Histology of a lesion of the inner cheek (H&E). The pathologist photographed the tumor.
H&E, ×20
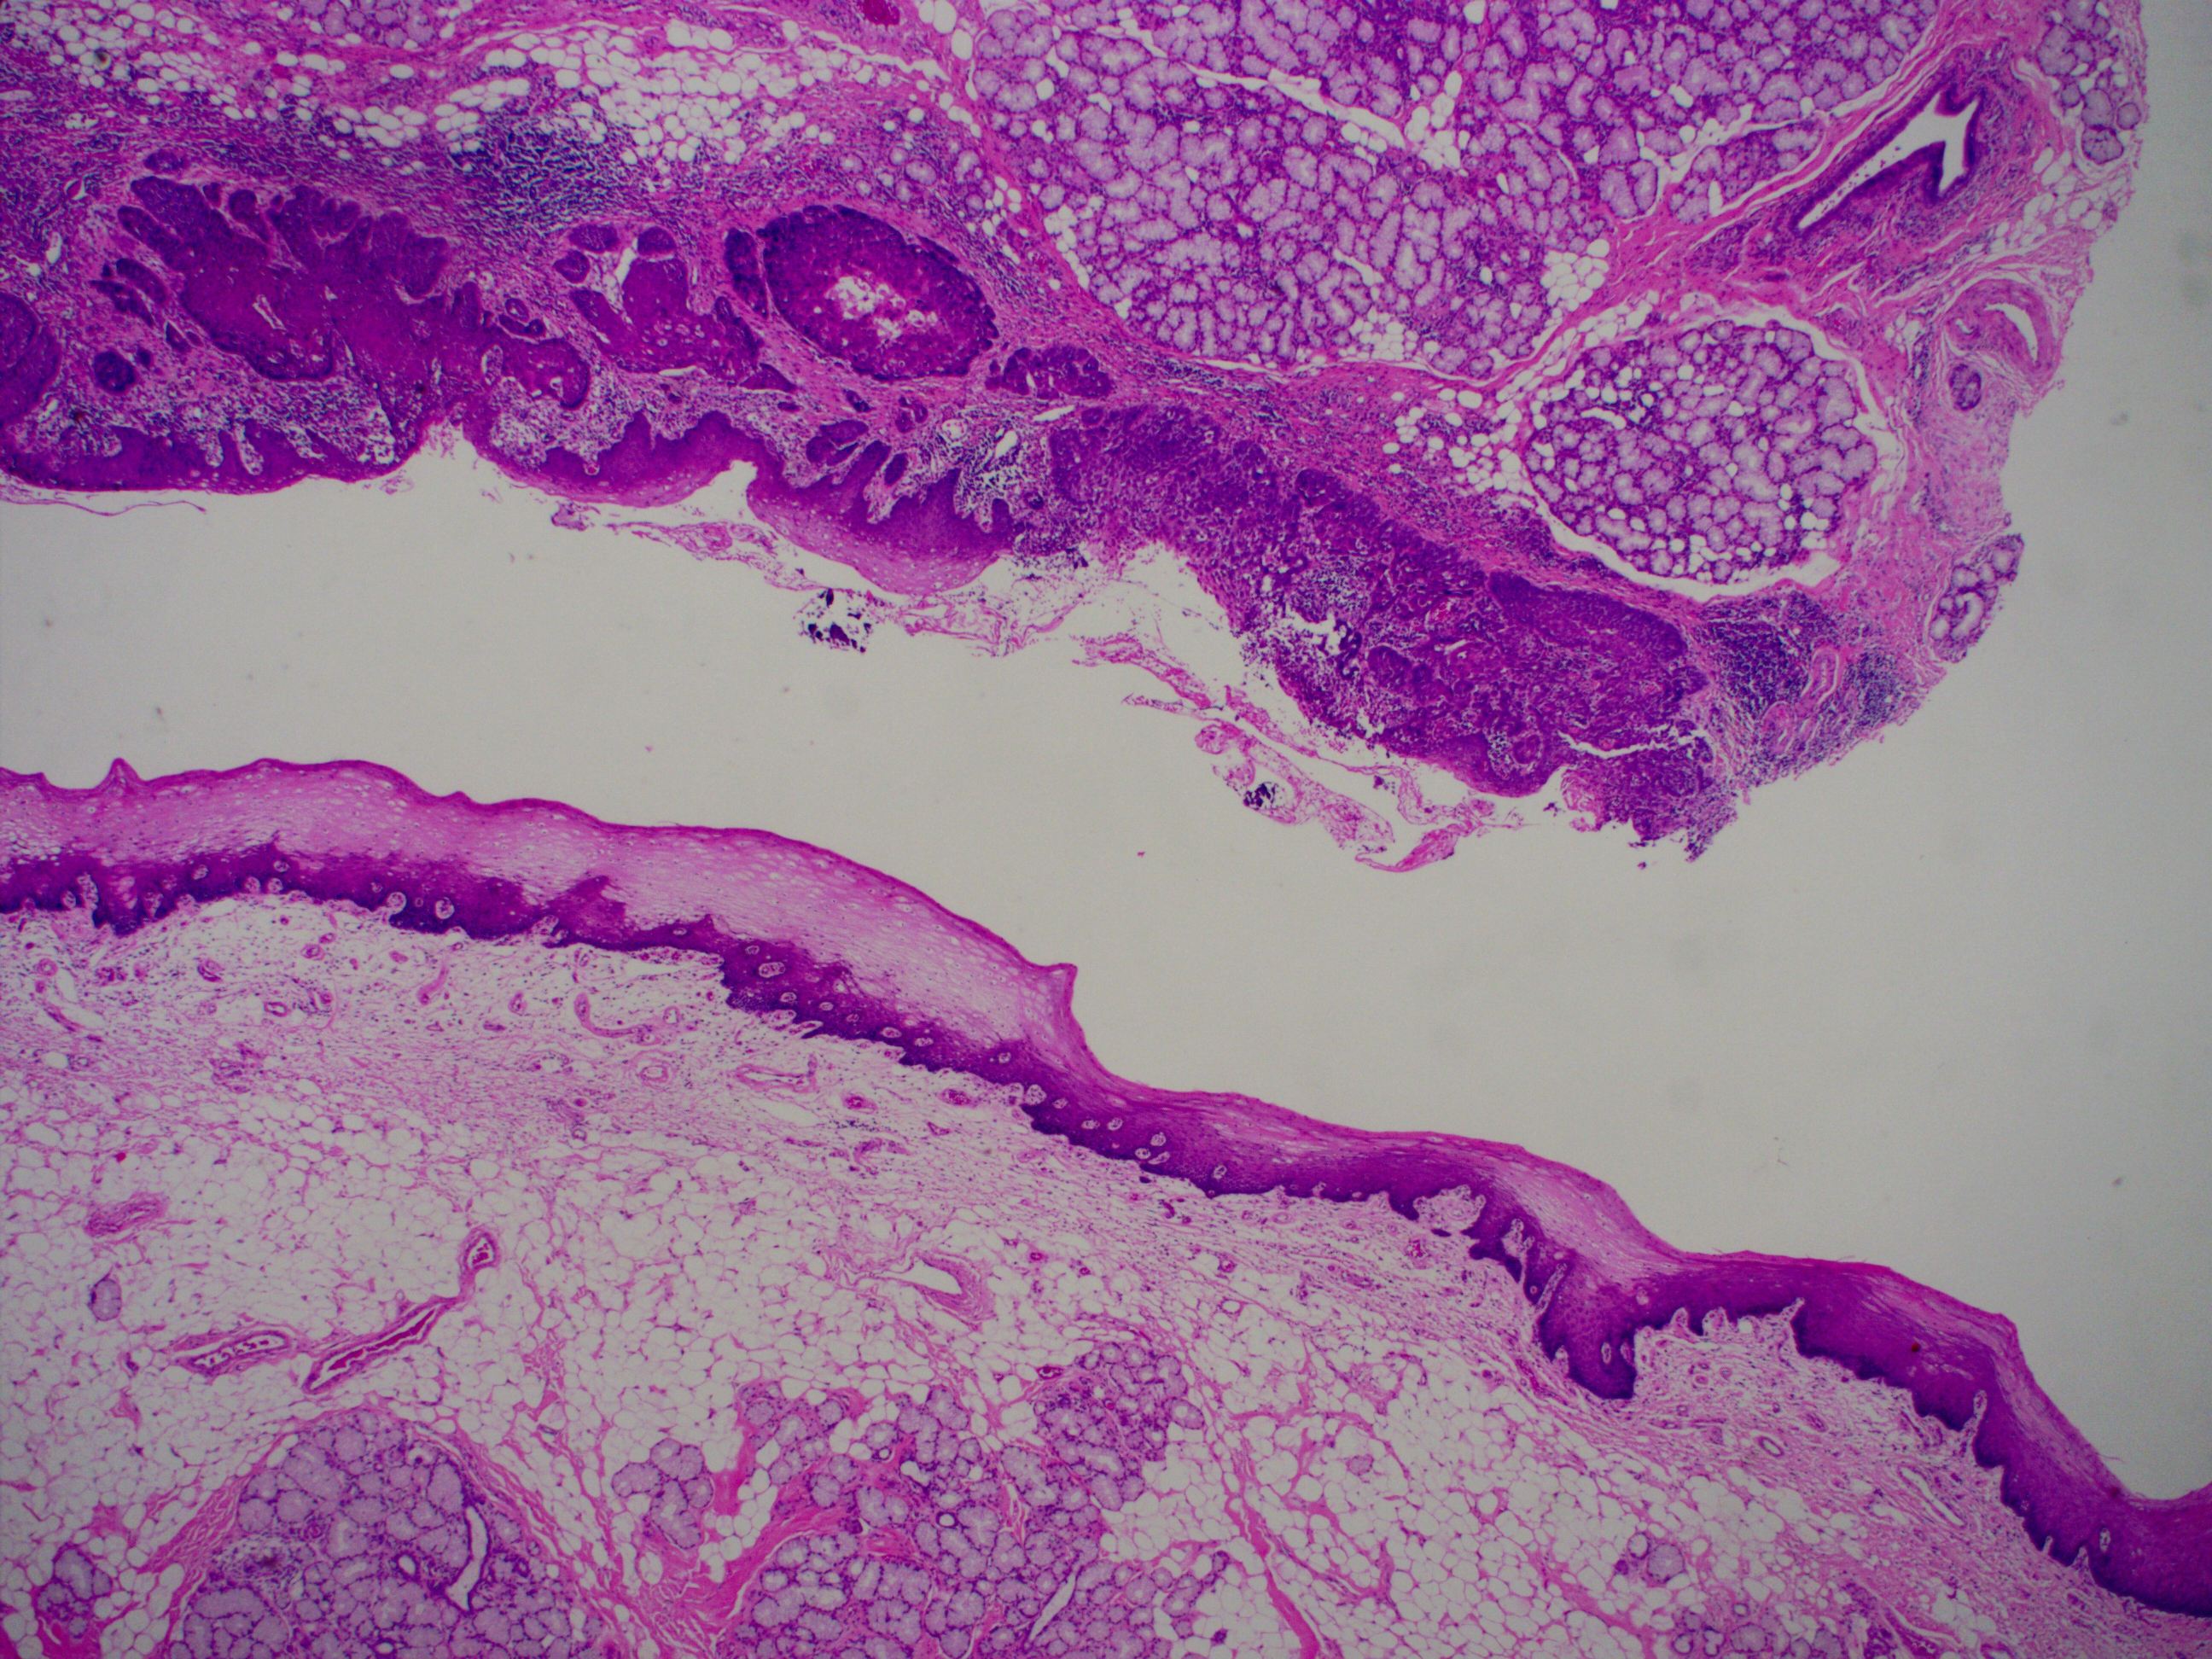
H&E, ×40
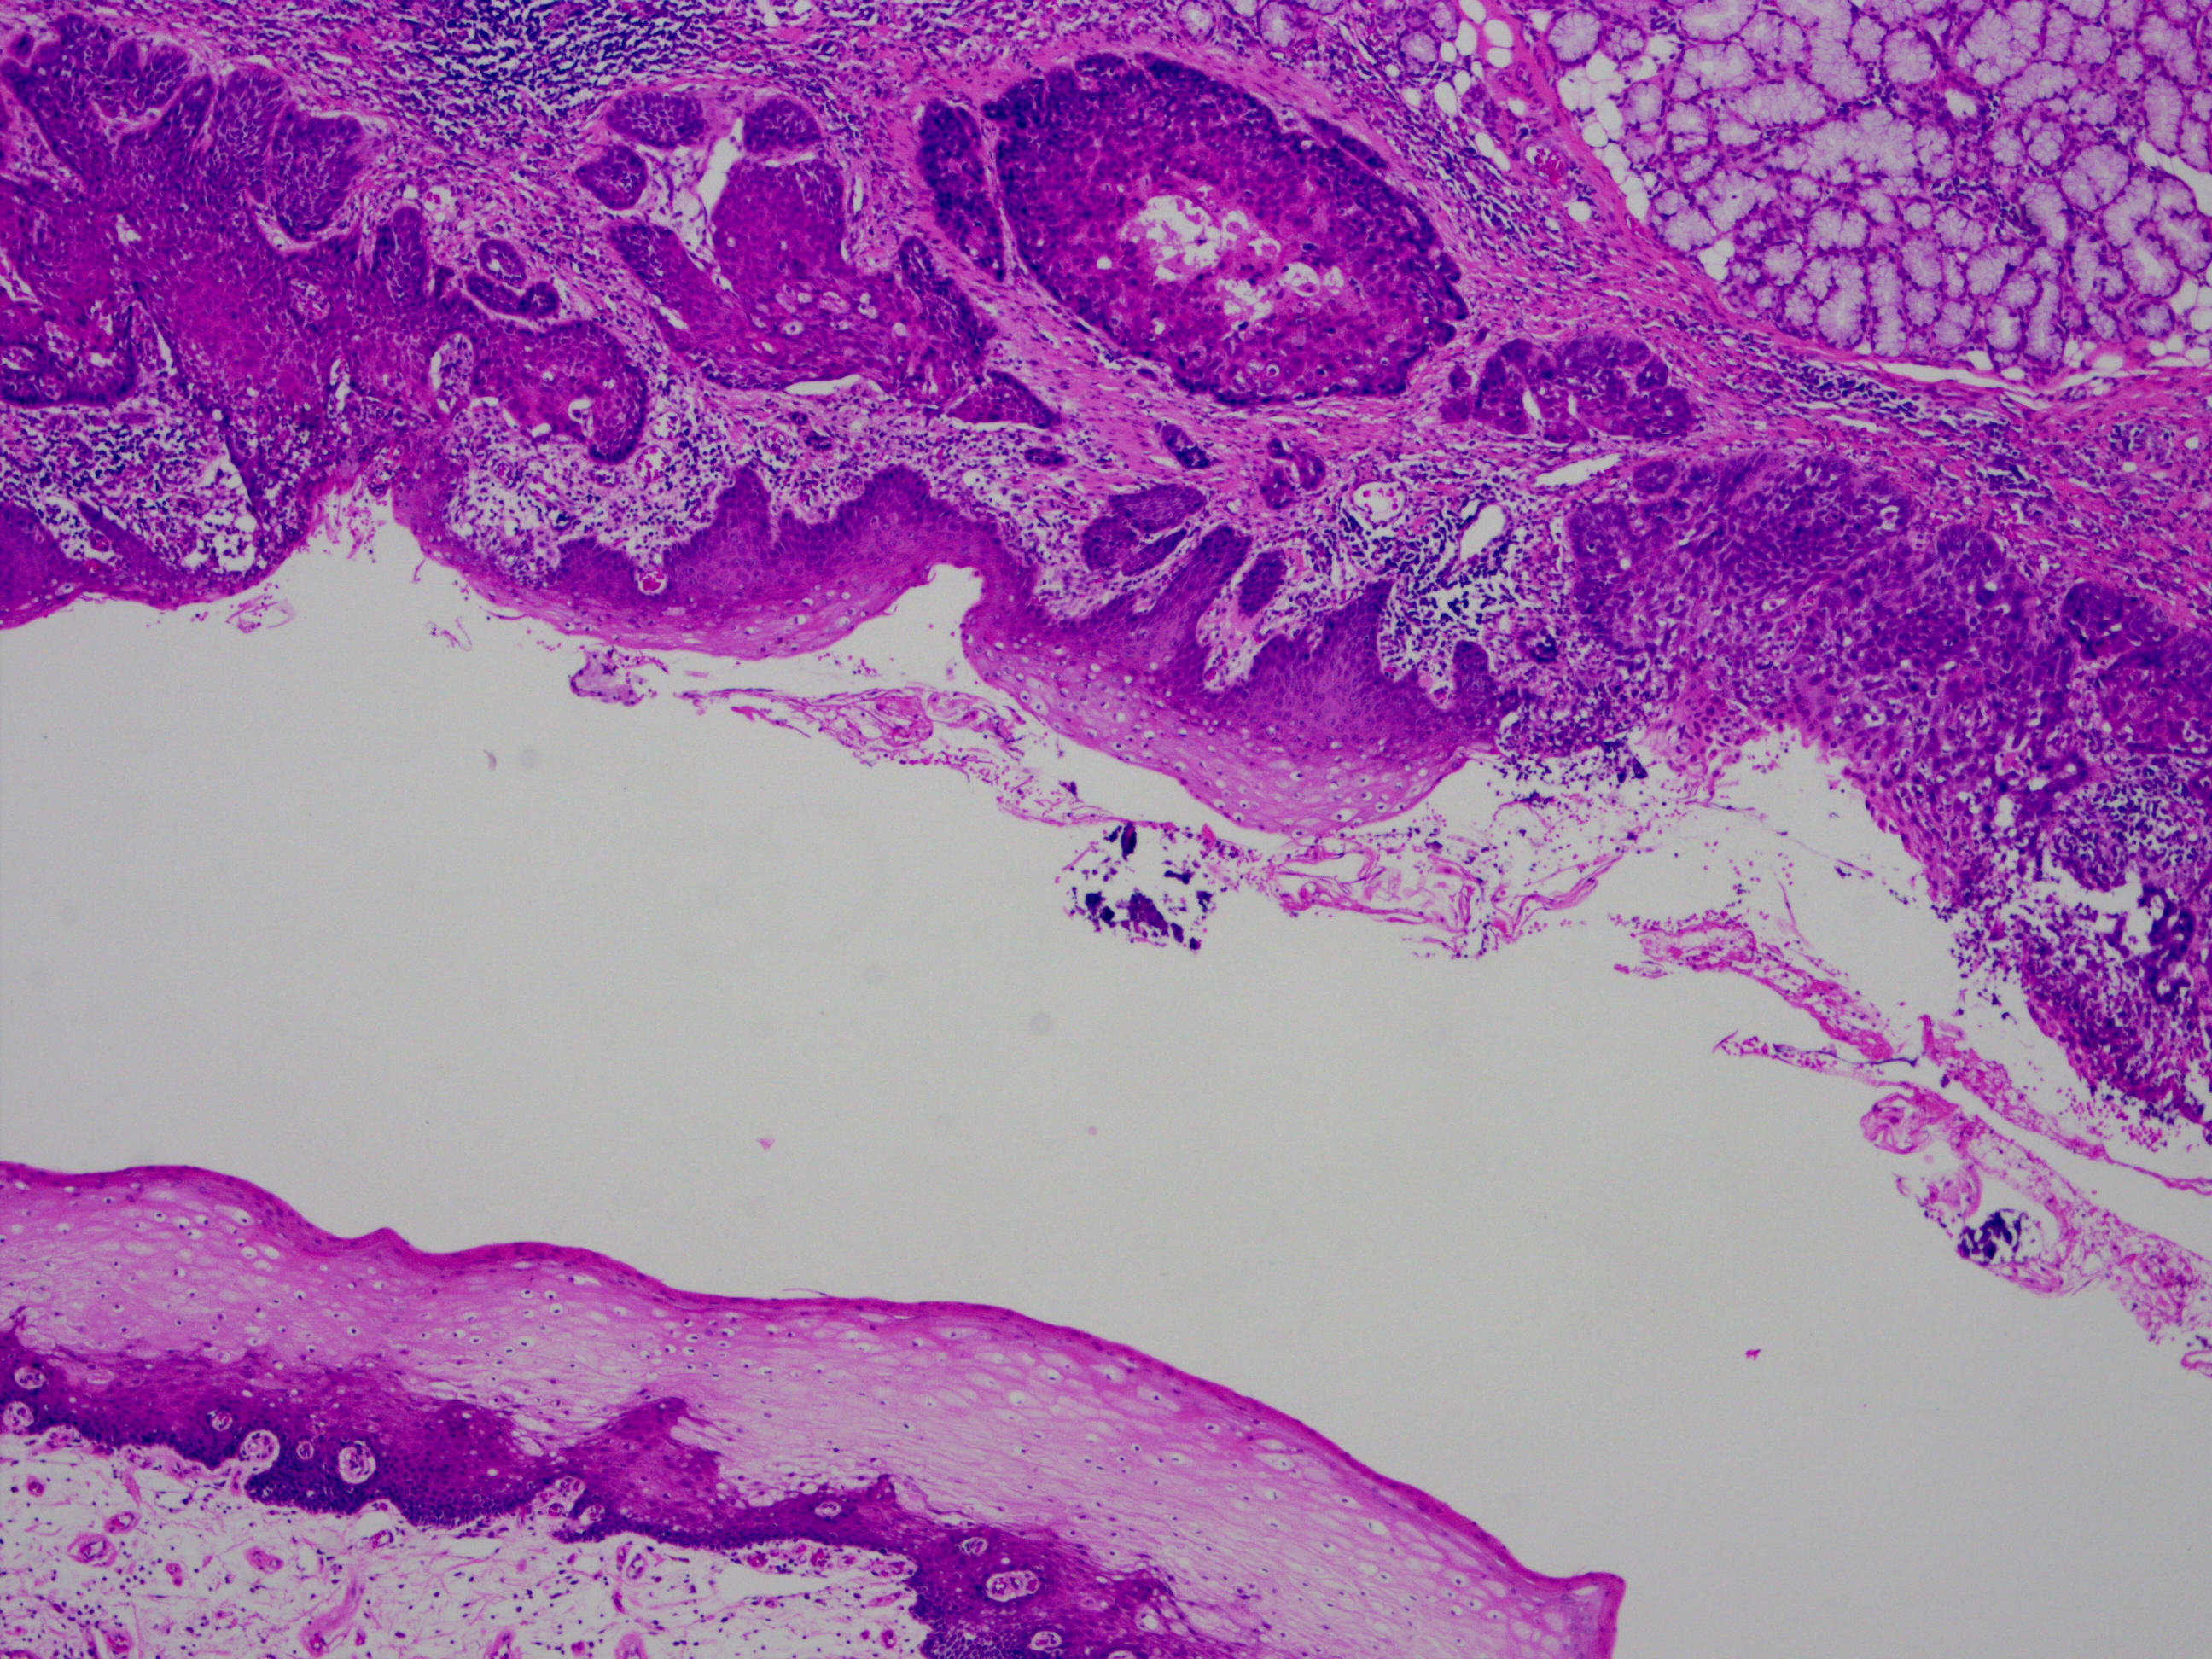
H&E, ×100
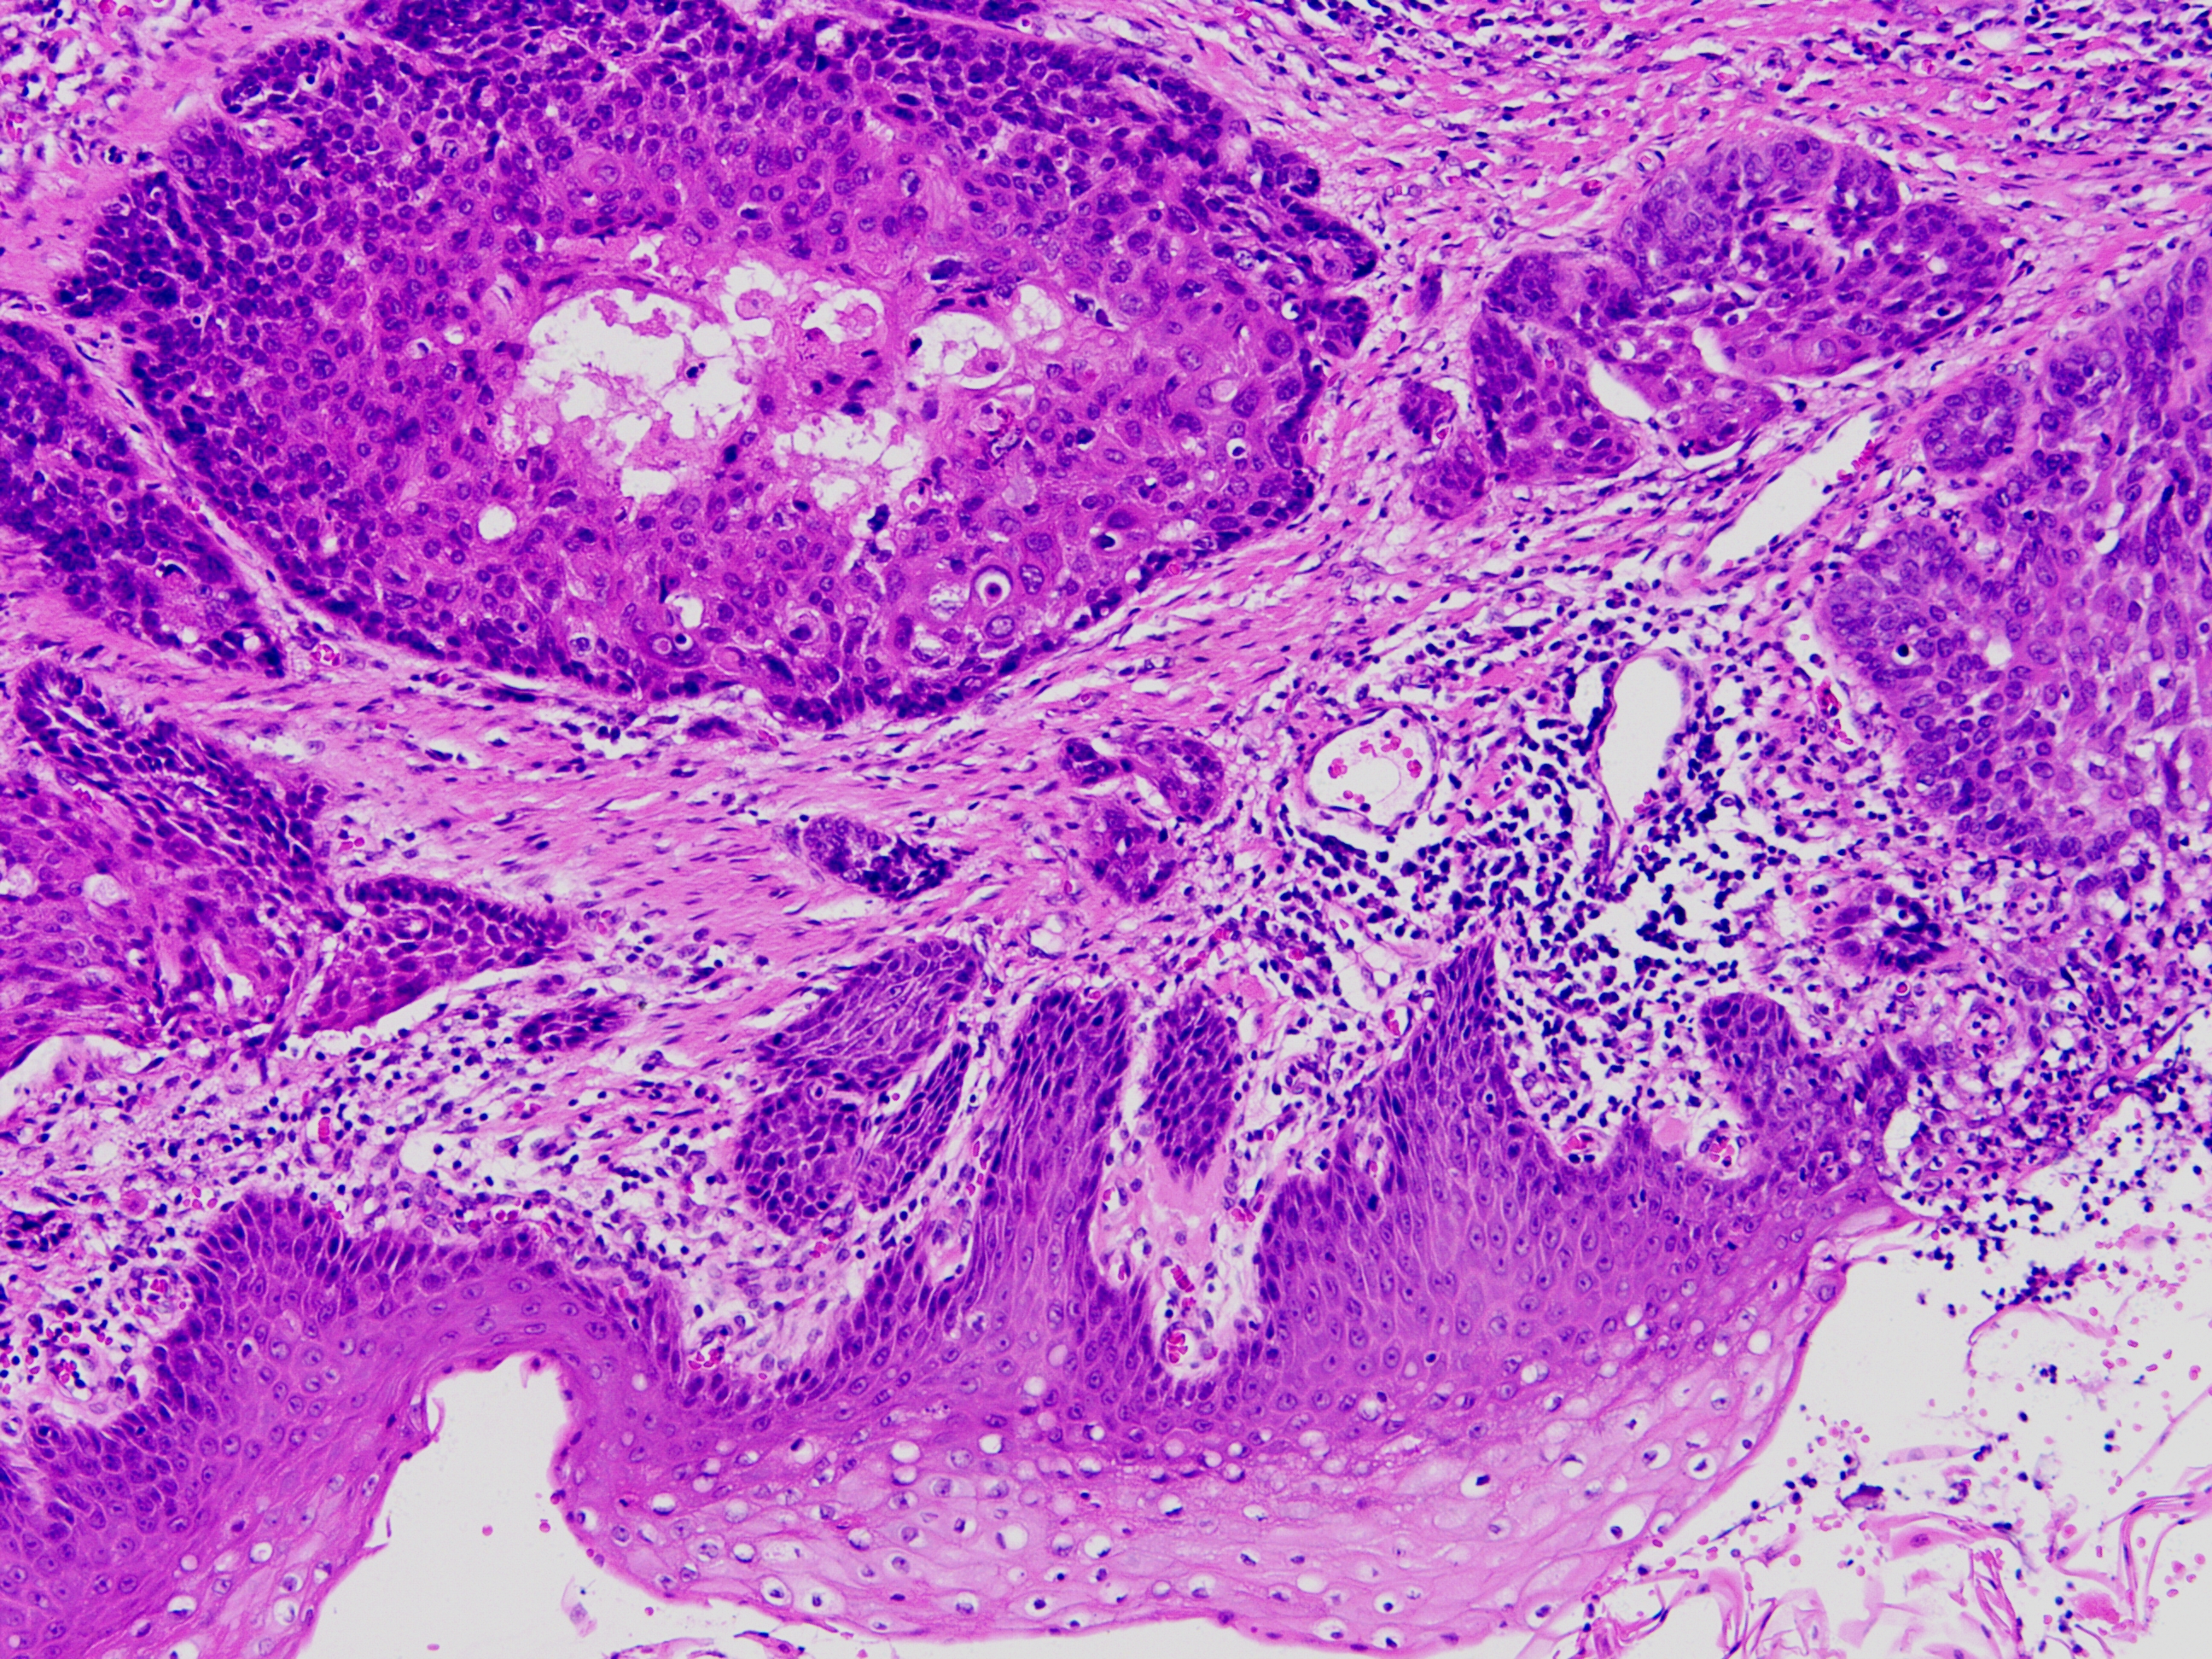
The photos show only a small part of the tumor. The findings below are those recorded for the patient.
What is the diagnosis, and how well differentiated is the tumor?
Moderately differentiated oral squamous cell carcinoma.
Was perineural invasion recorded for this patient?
No, none was recorded.
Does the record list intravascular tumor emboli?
Yes, this was recorded.
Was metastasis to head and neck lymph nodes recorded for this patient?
Yes.
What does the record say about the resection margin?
Negative.